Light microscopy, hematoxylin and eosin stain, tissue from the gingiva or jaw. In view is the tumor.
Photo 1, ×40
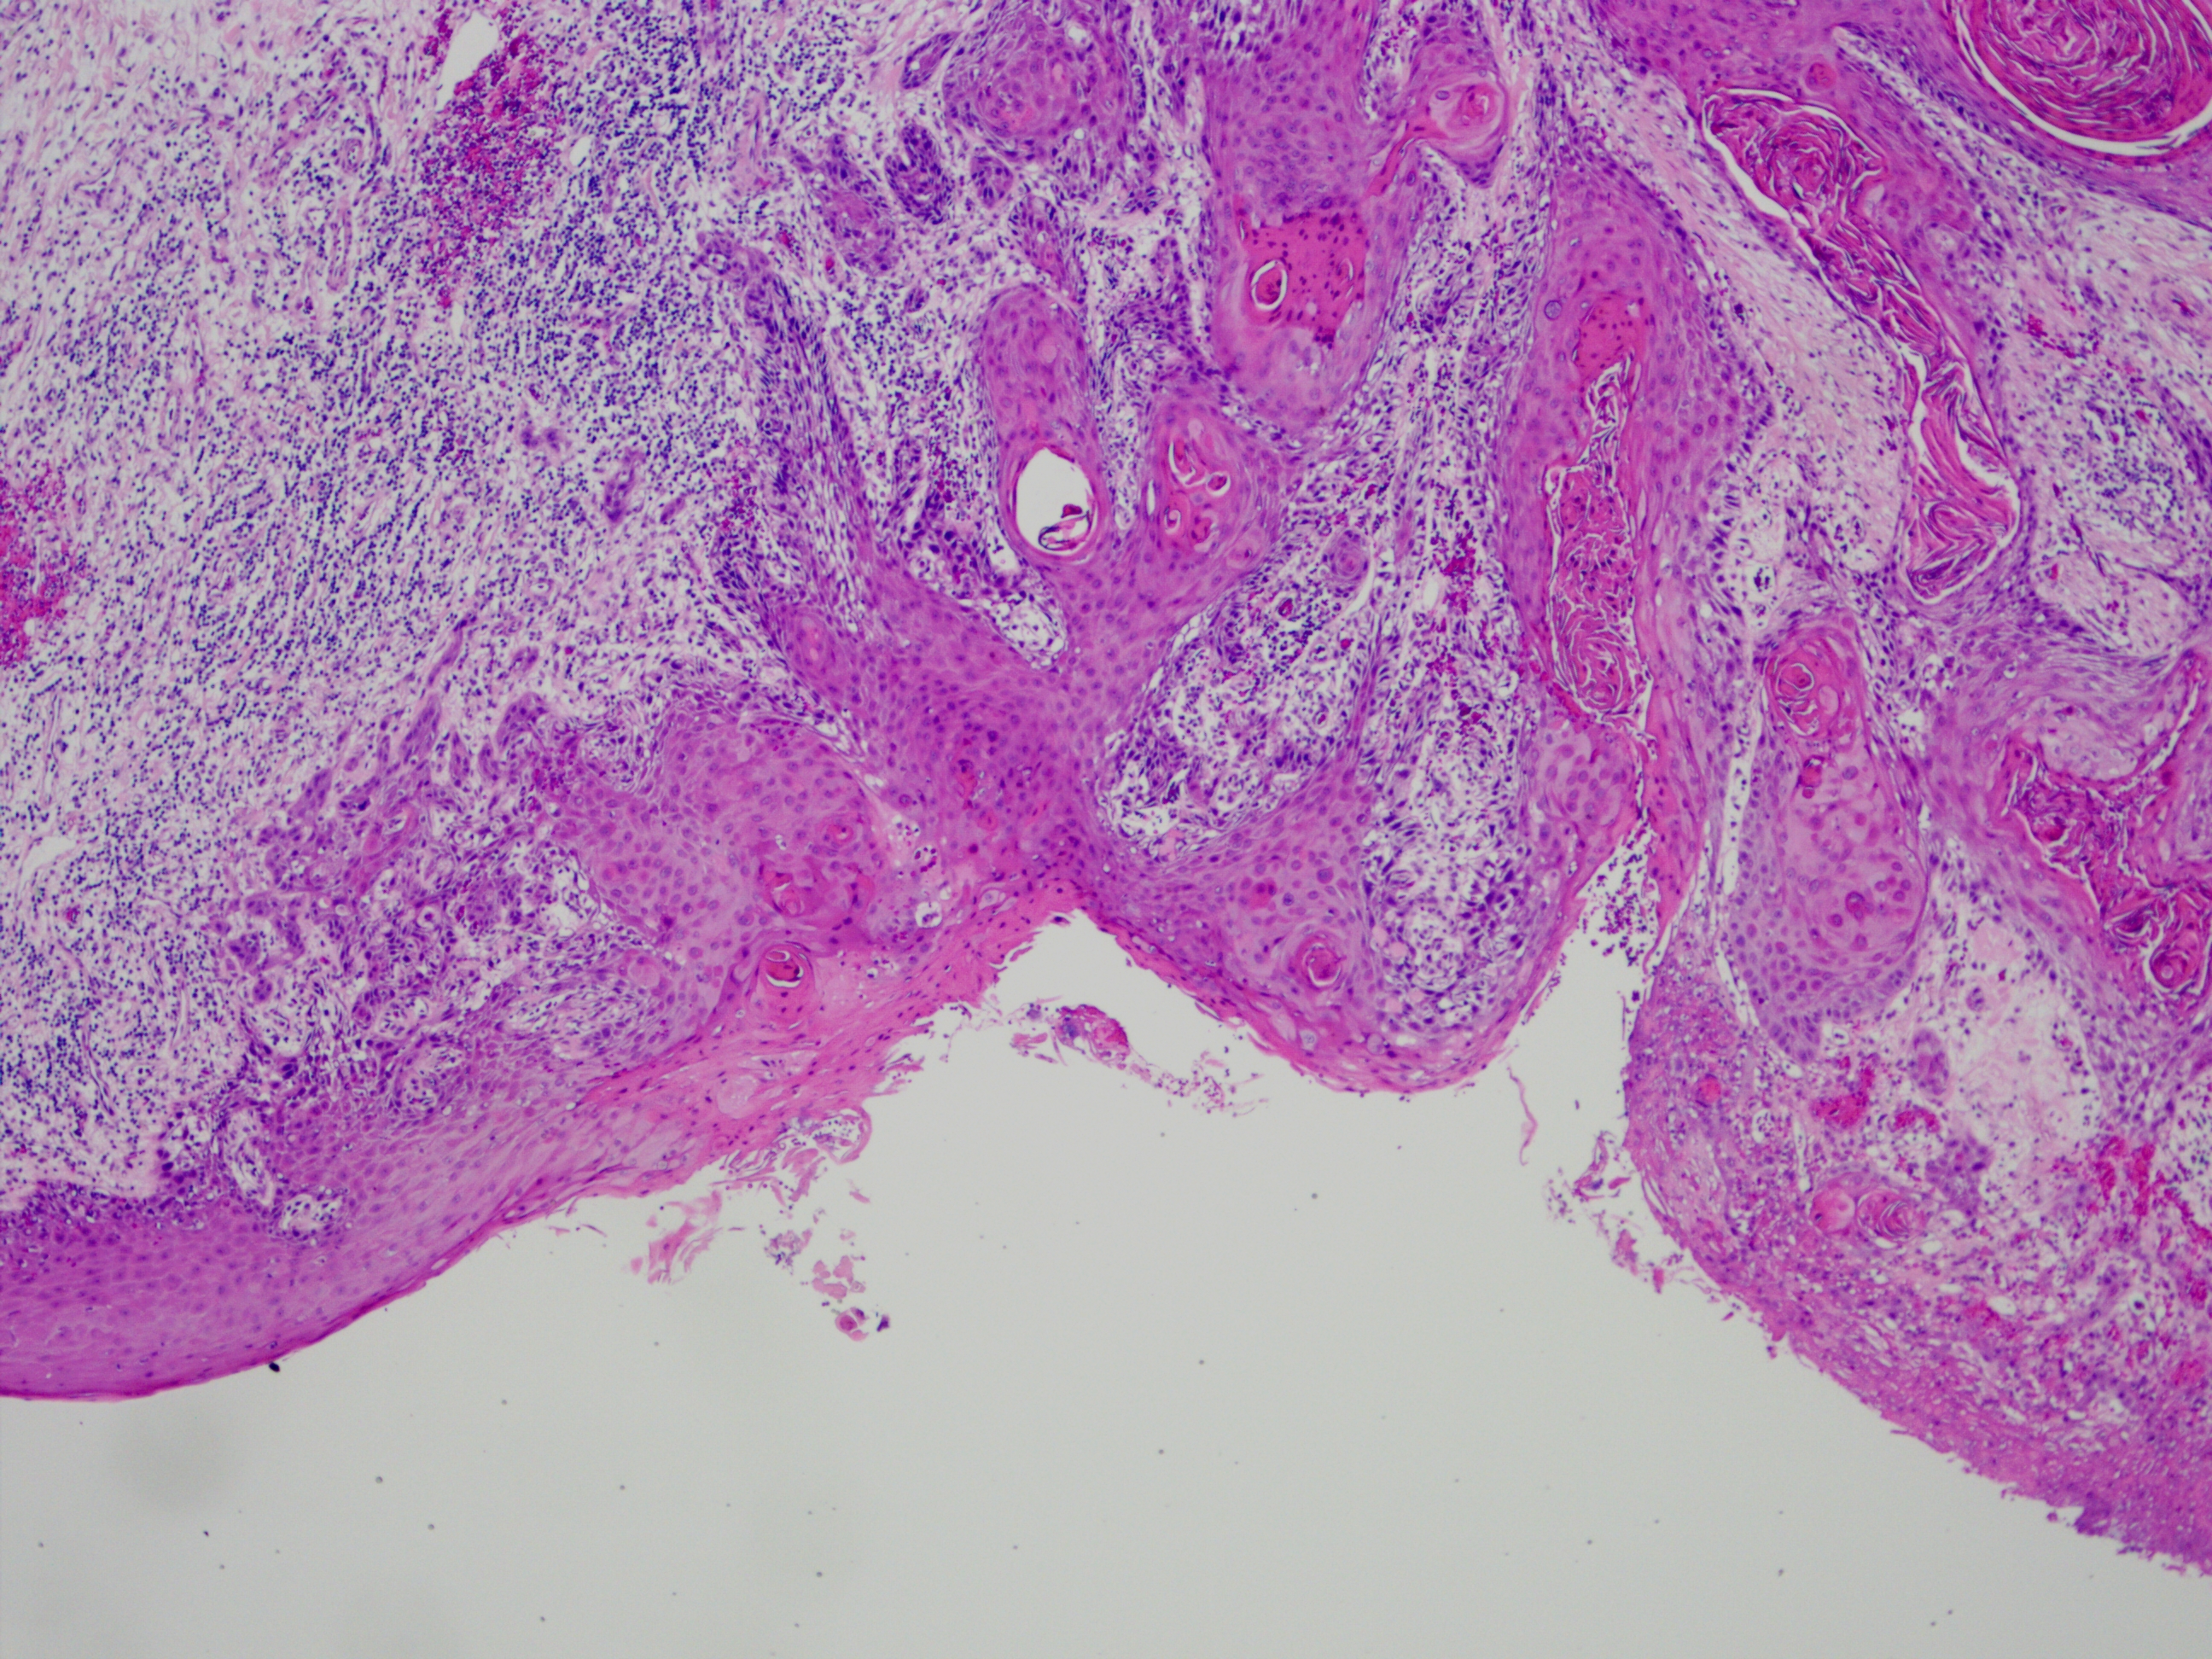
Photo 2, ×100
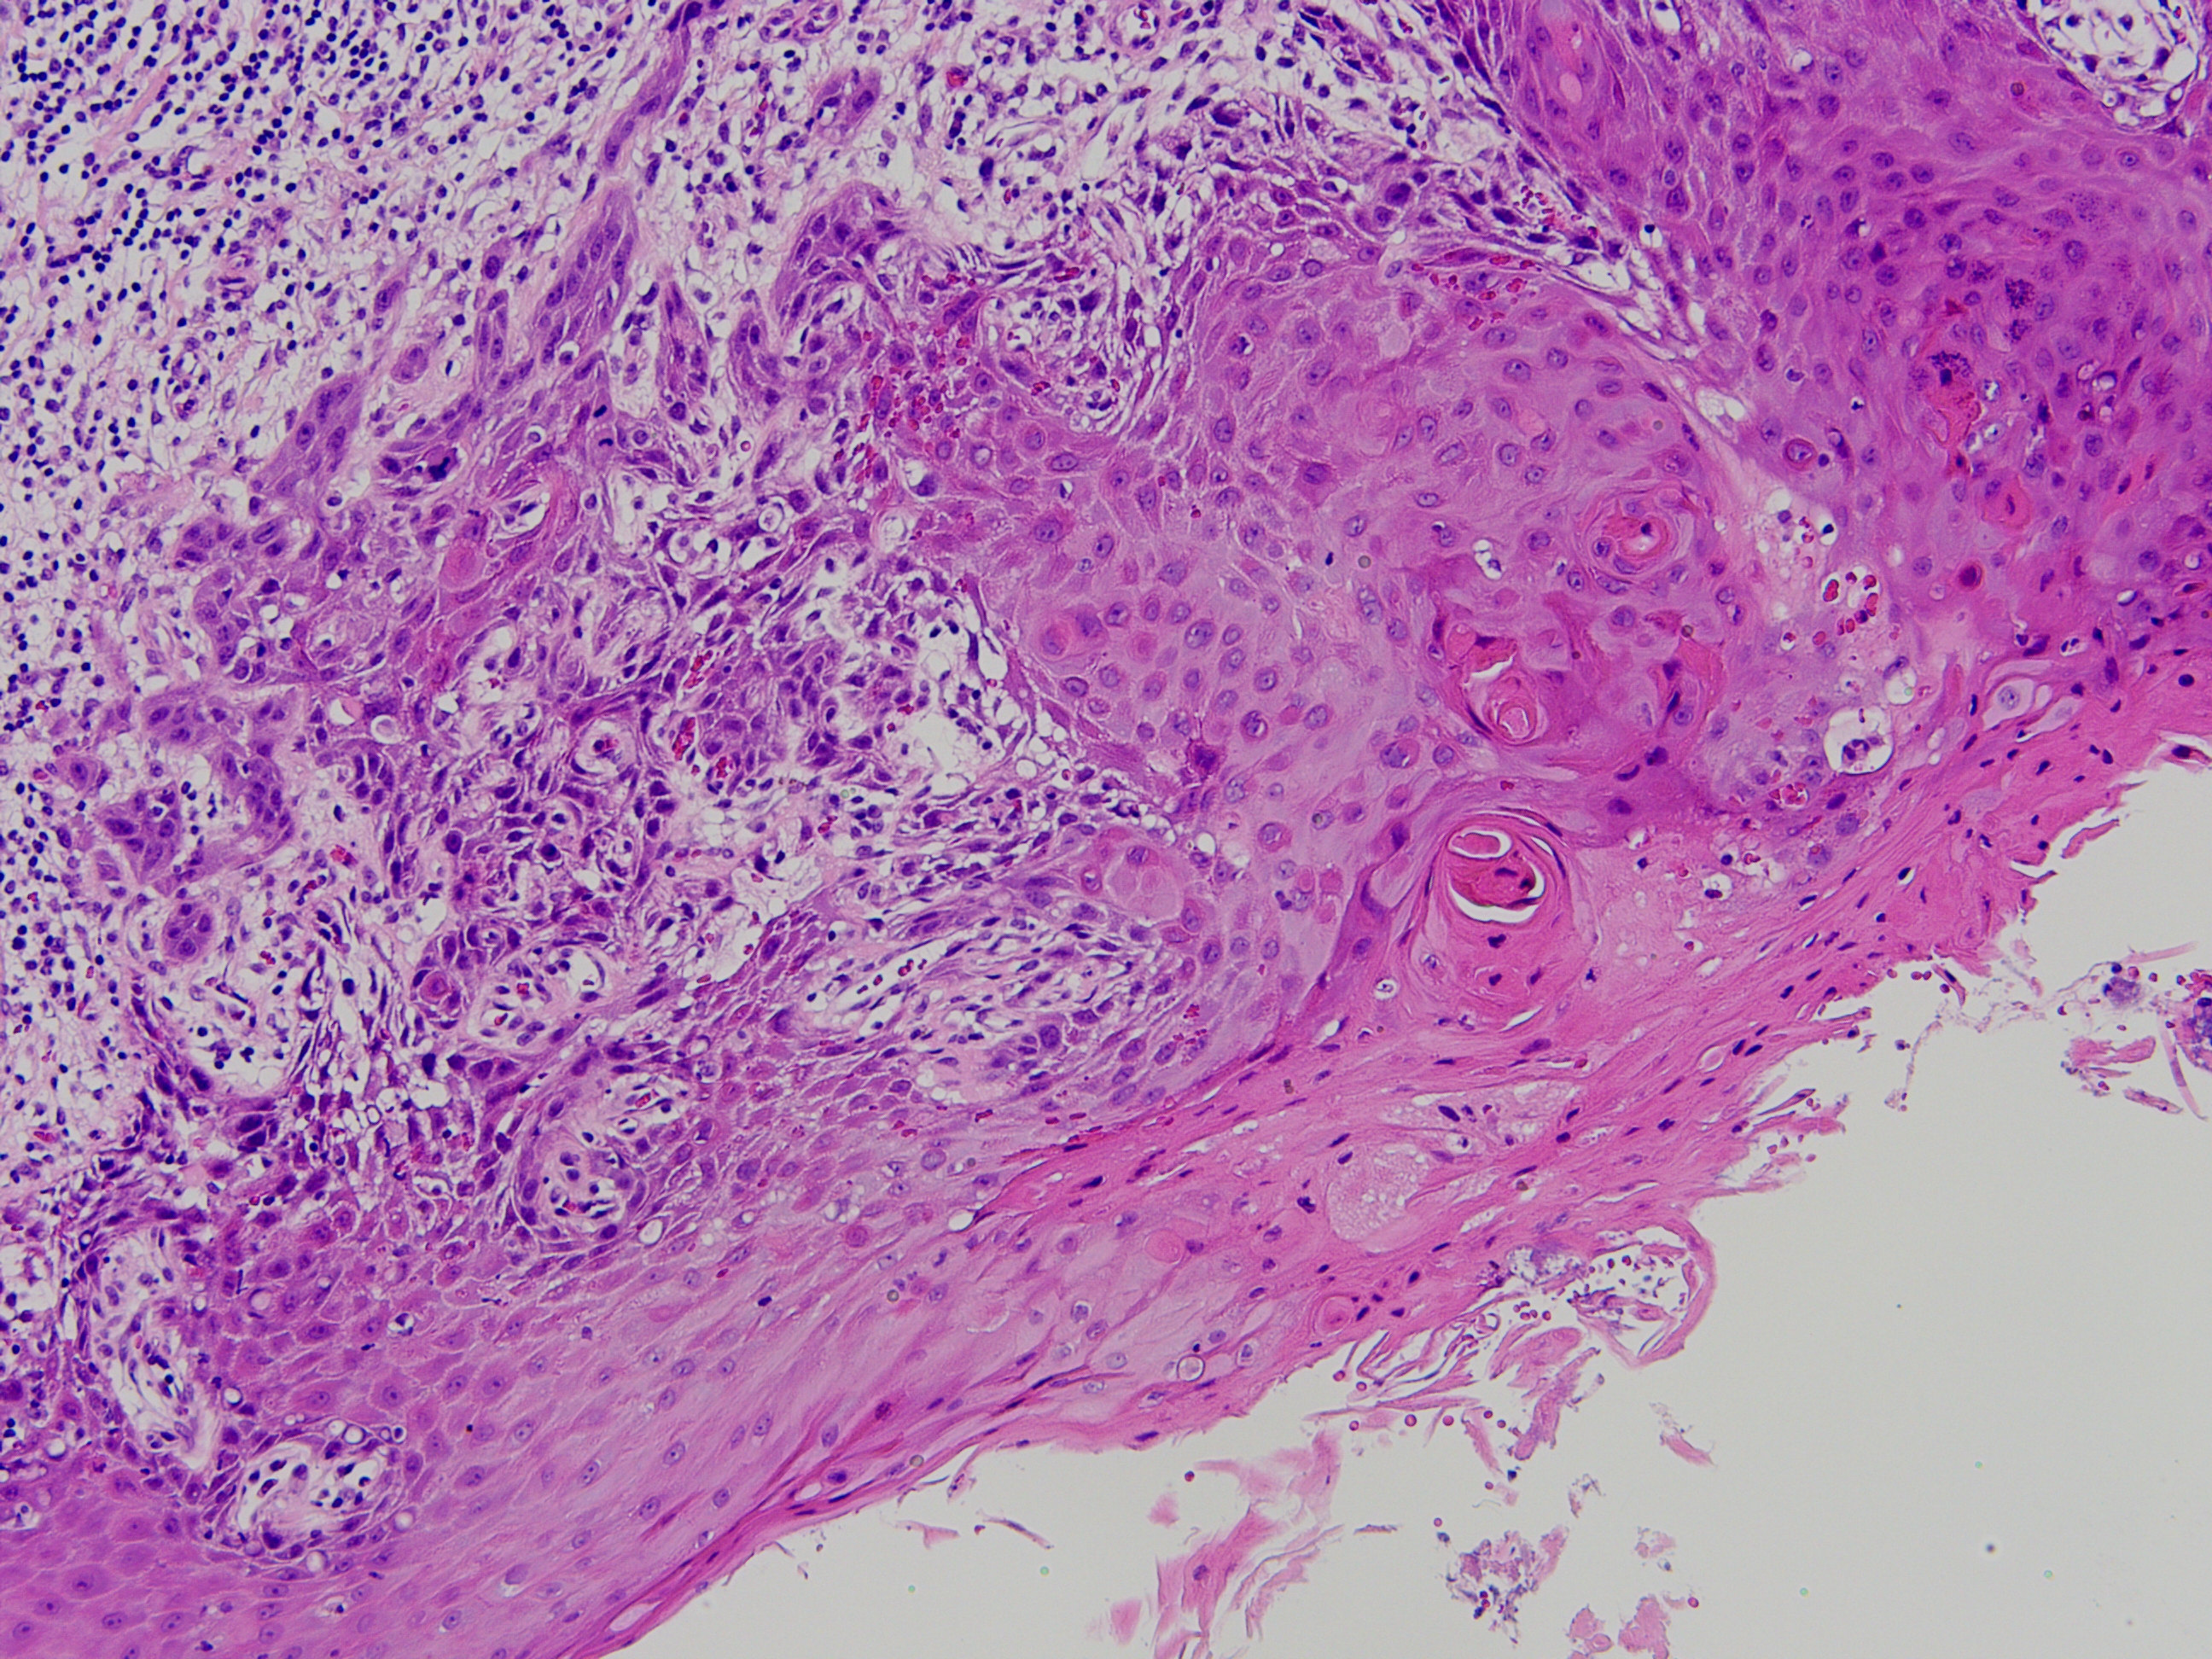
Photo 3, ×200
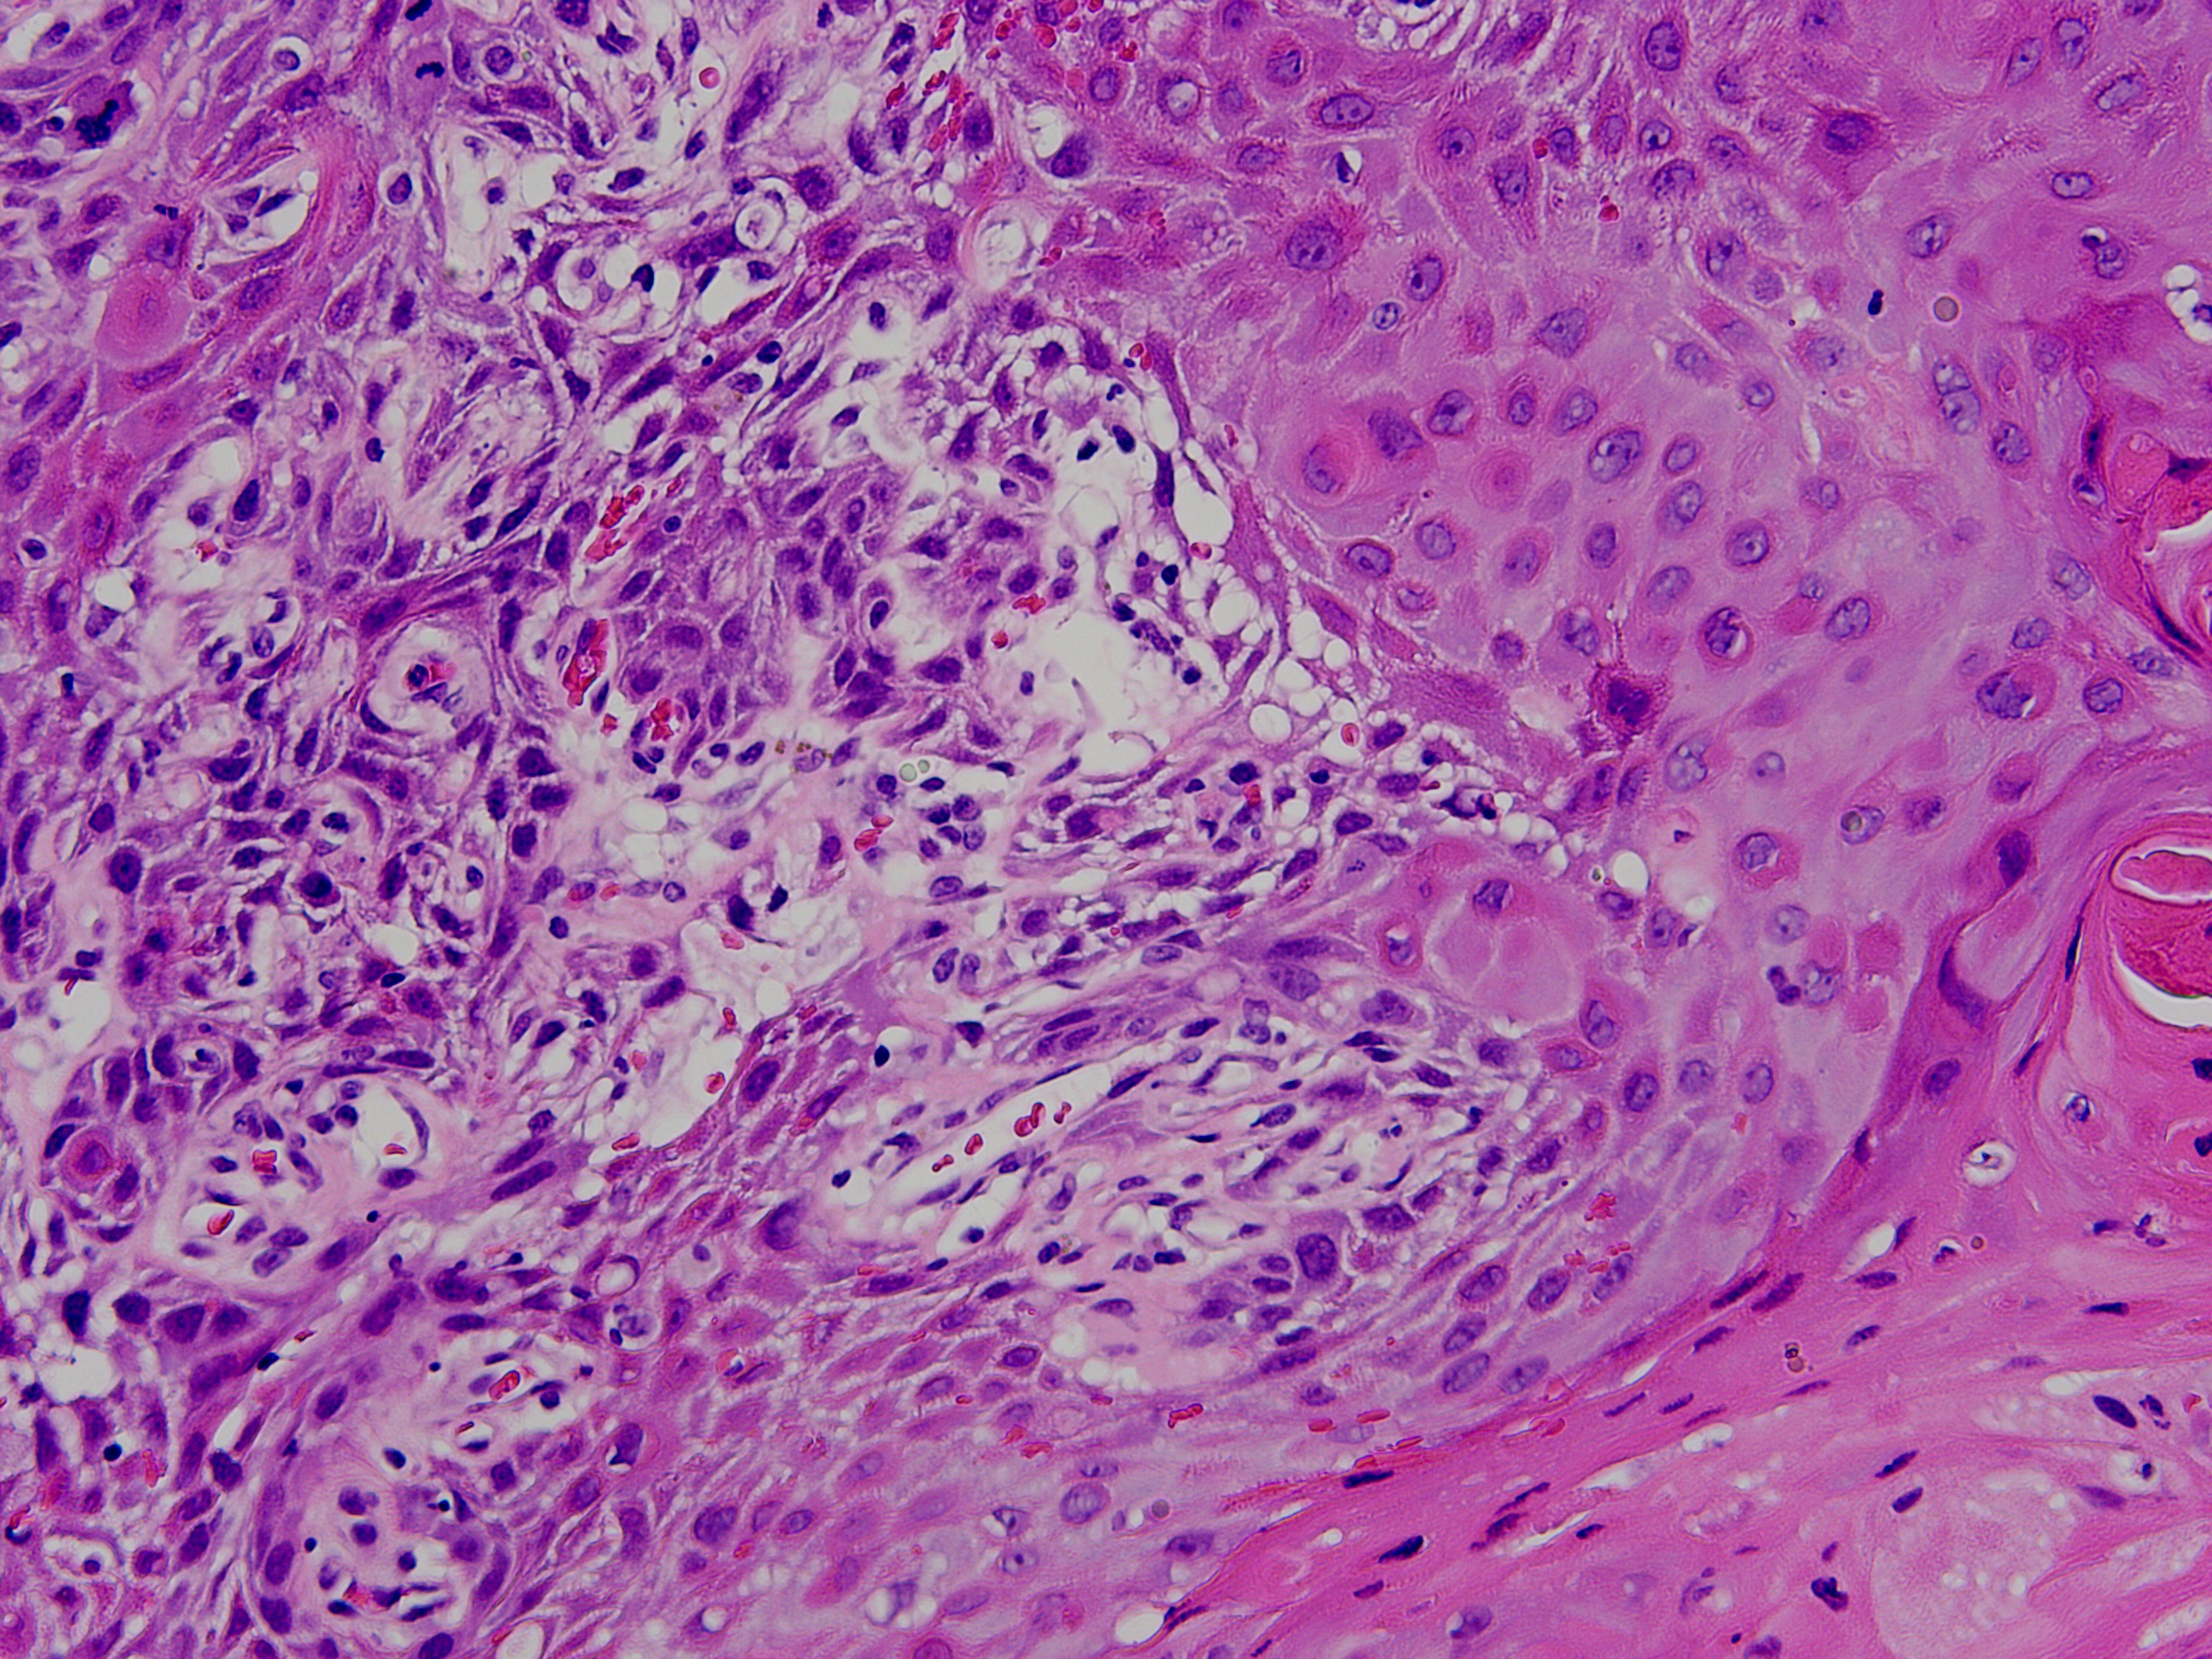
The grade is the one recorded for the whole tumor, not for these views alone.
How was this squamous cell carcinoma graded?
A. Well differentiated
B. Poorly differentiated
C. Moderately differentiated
Moderately differentiated (option C).